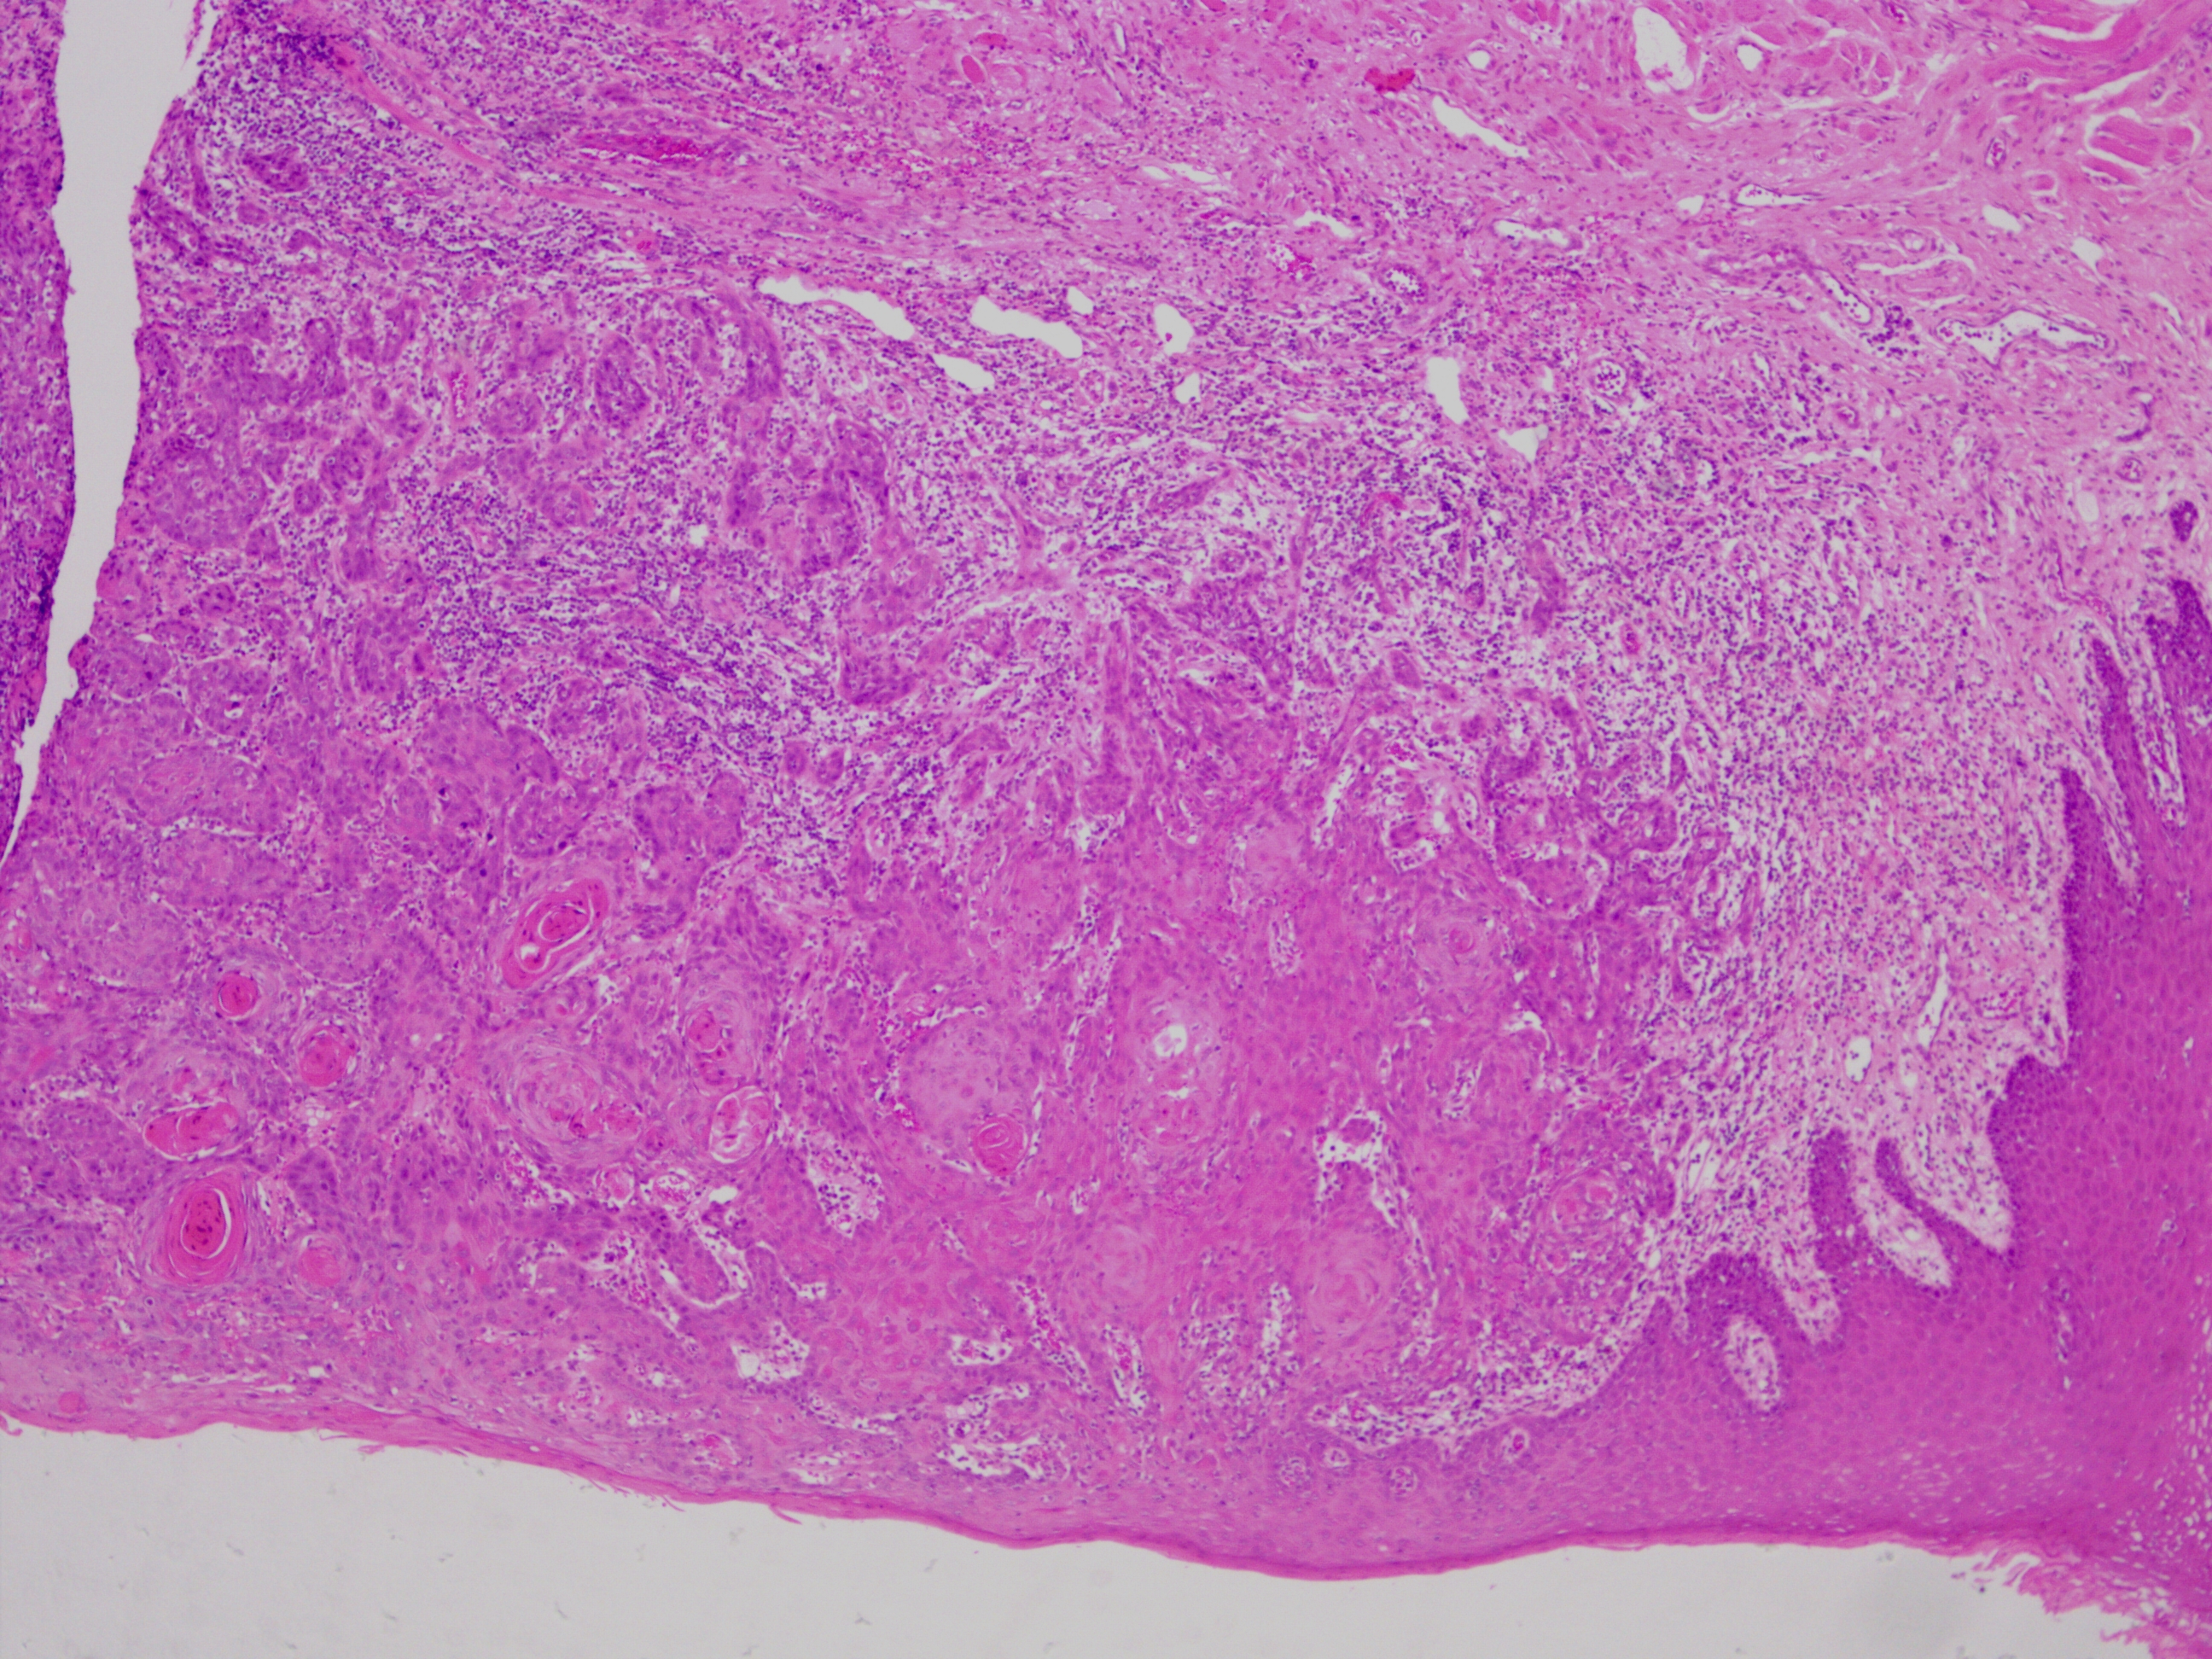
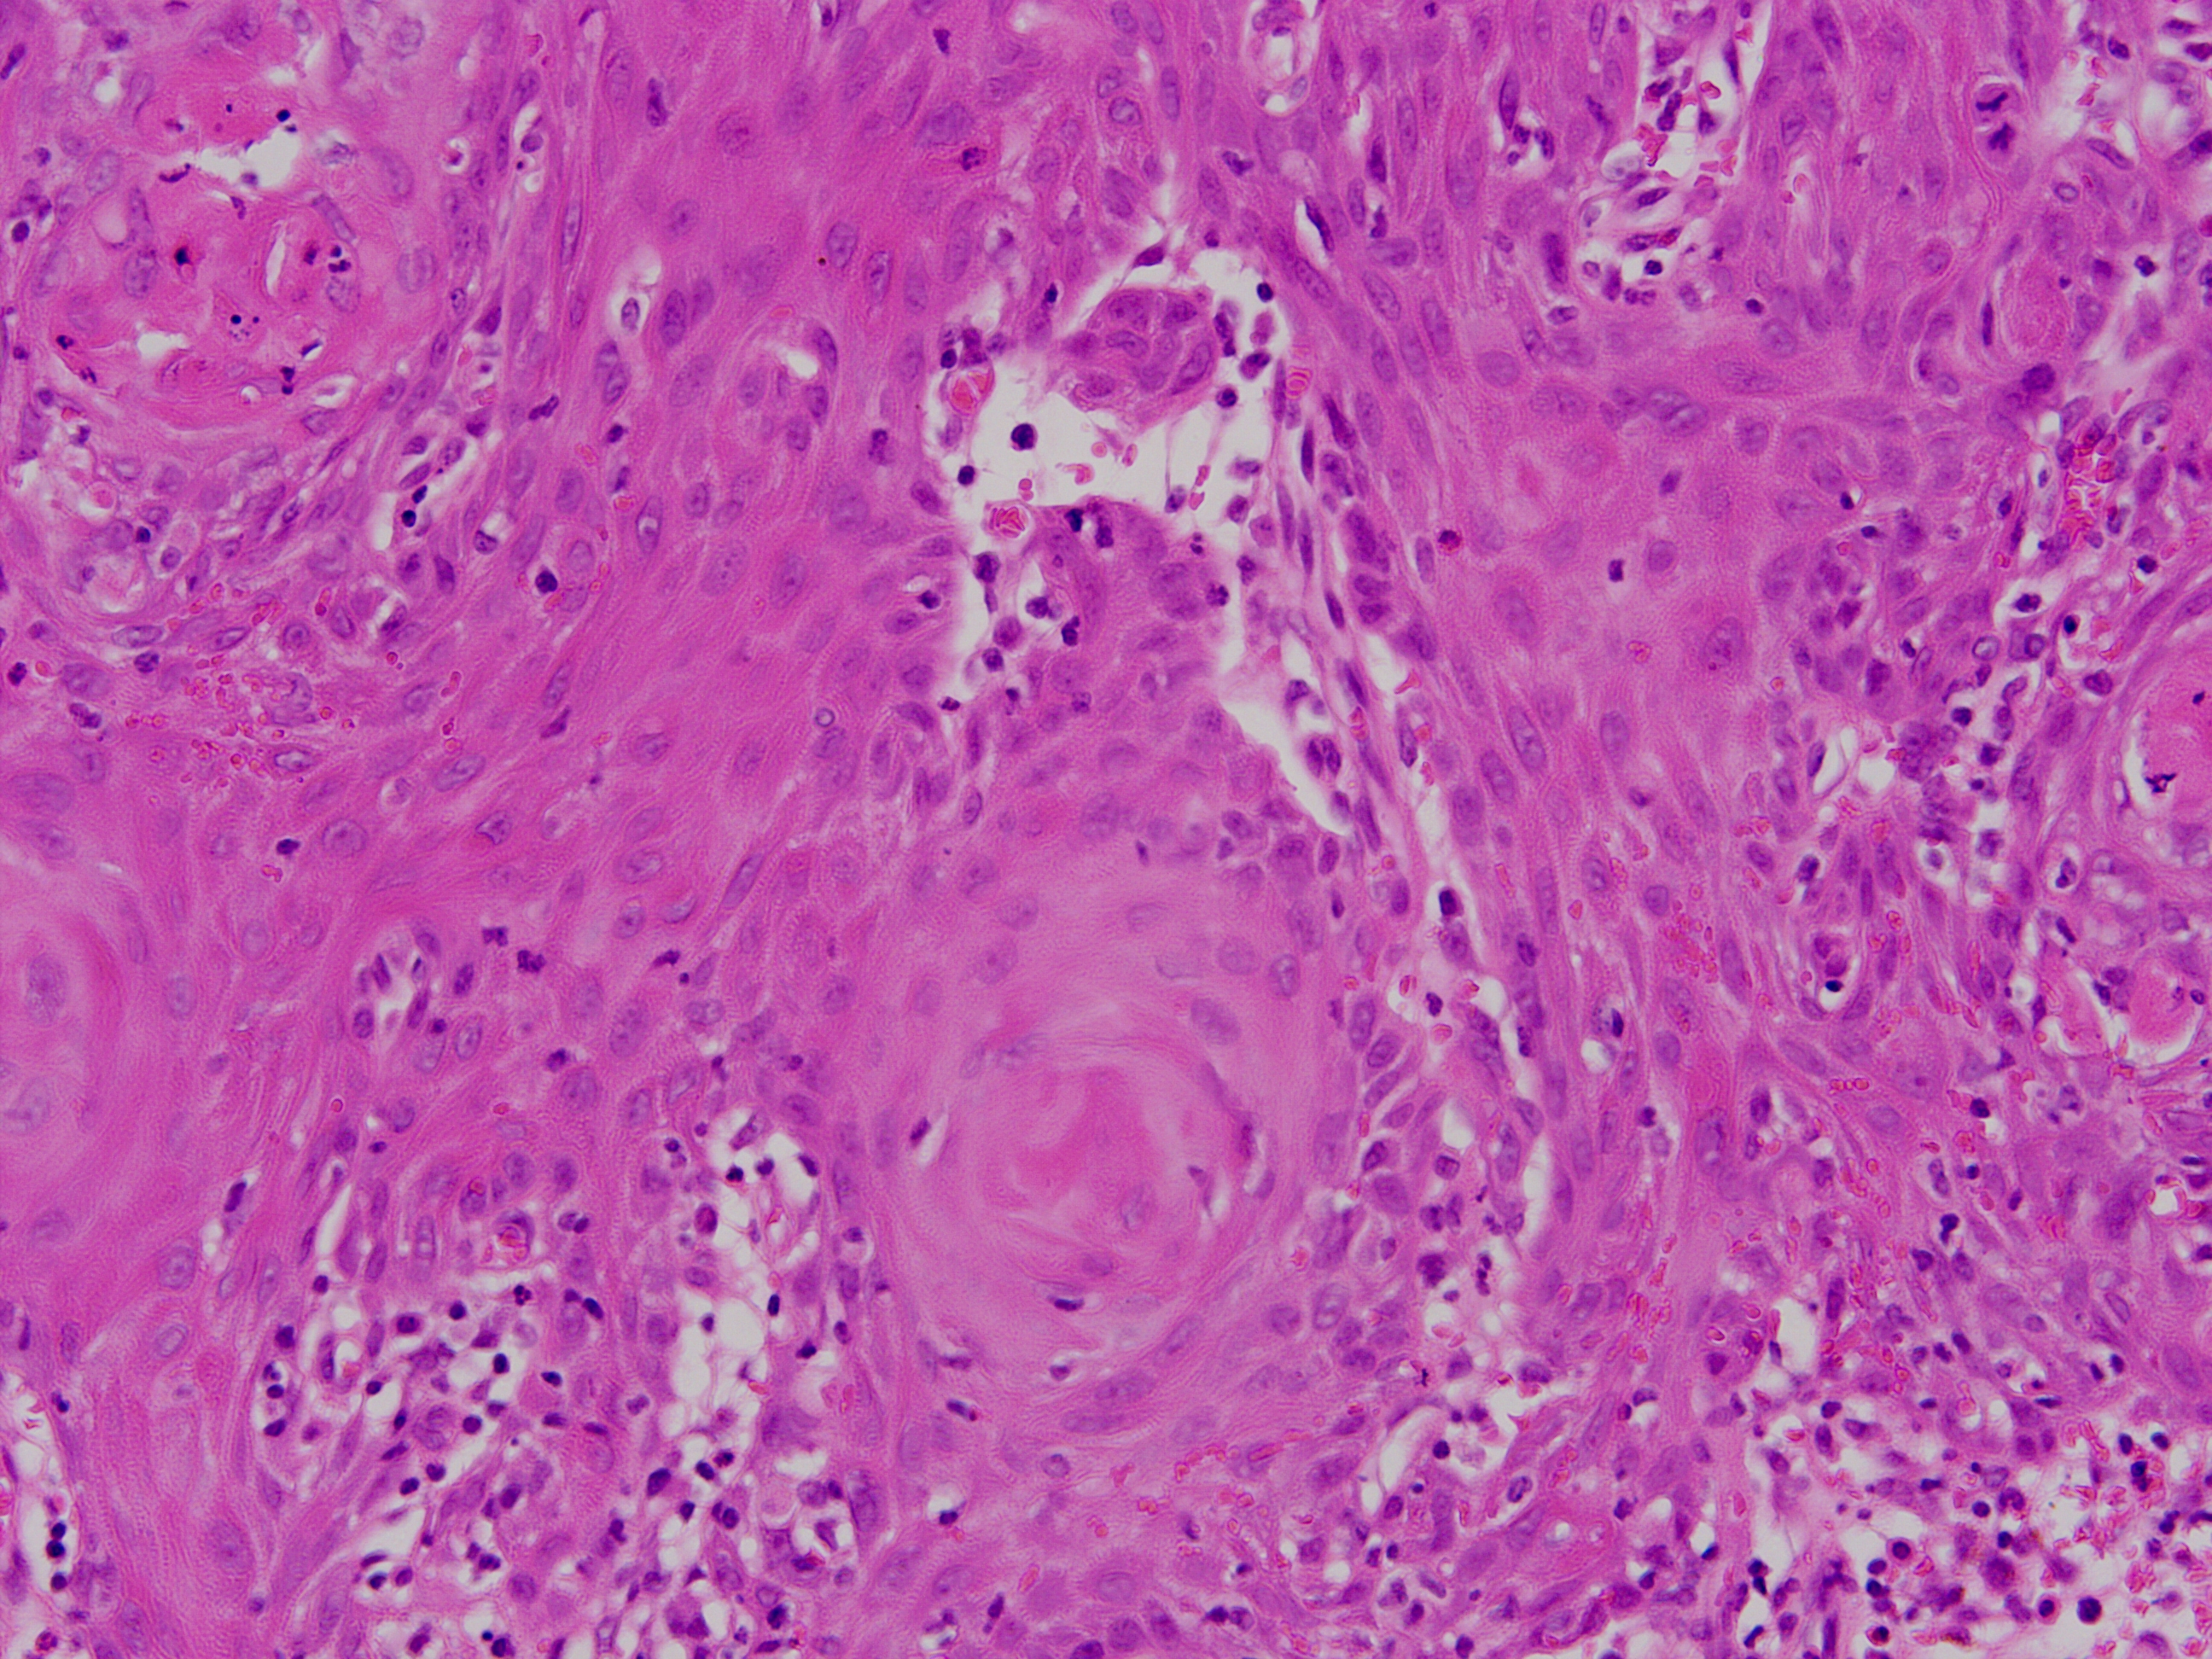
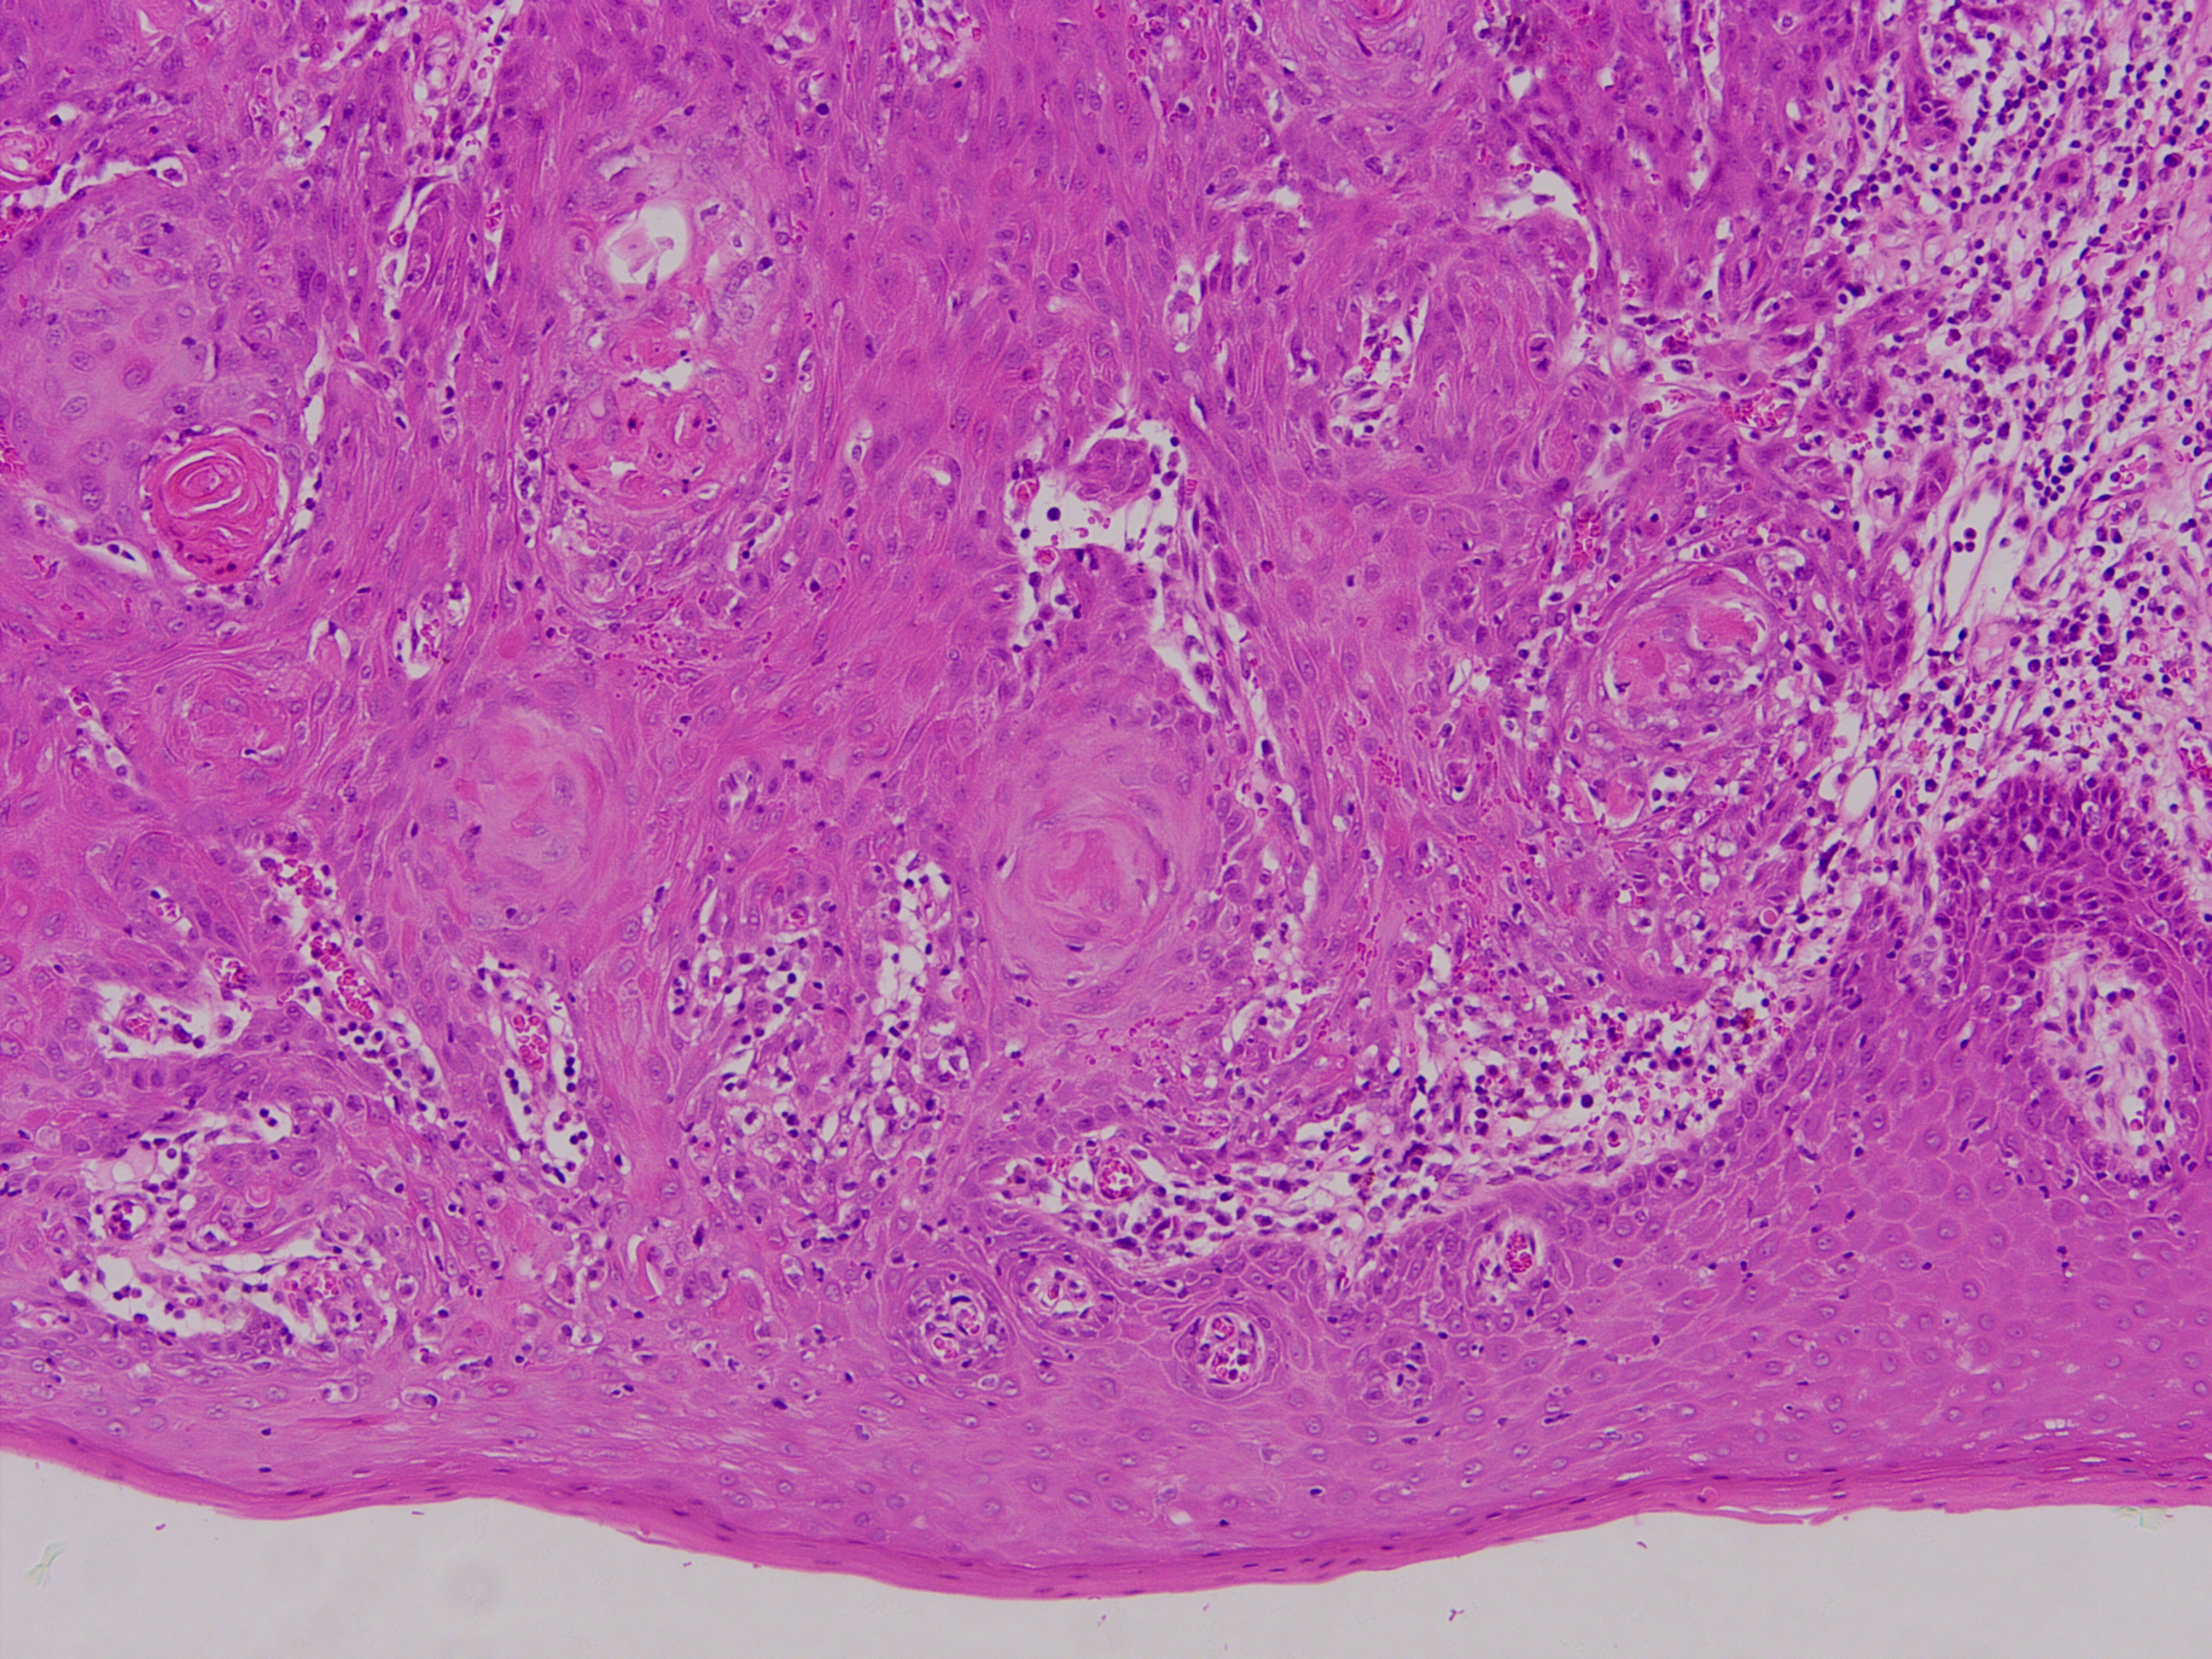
Light microscopy, hematoxylin and eosin stain, tissue from the tongue. In view is the lesion using 4x, 20x and 10x objectives, in that order.
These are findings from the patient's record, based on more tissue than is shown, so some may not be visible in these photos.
{"diagnosis": "squamous cell carcinoma", "differentiation": "moderately differentiated", "recorded_in_chart": {"perineural_invasion": false, "vascular_invasion": false, "lymph_node_metastasis": false, "surgical_margin": "clear of tumor"}}